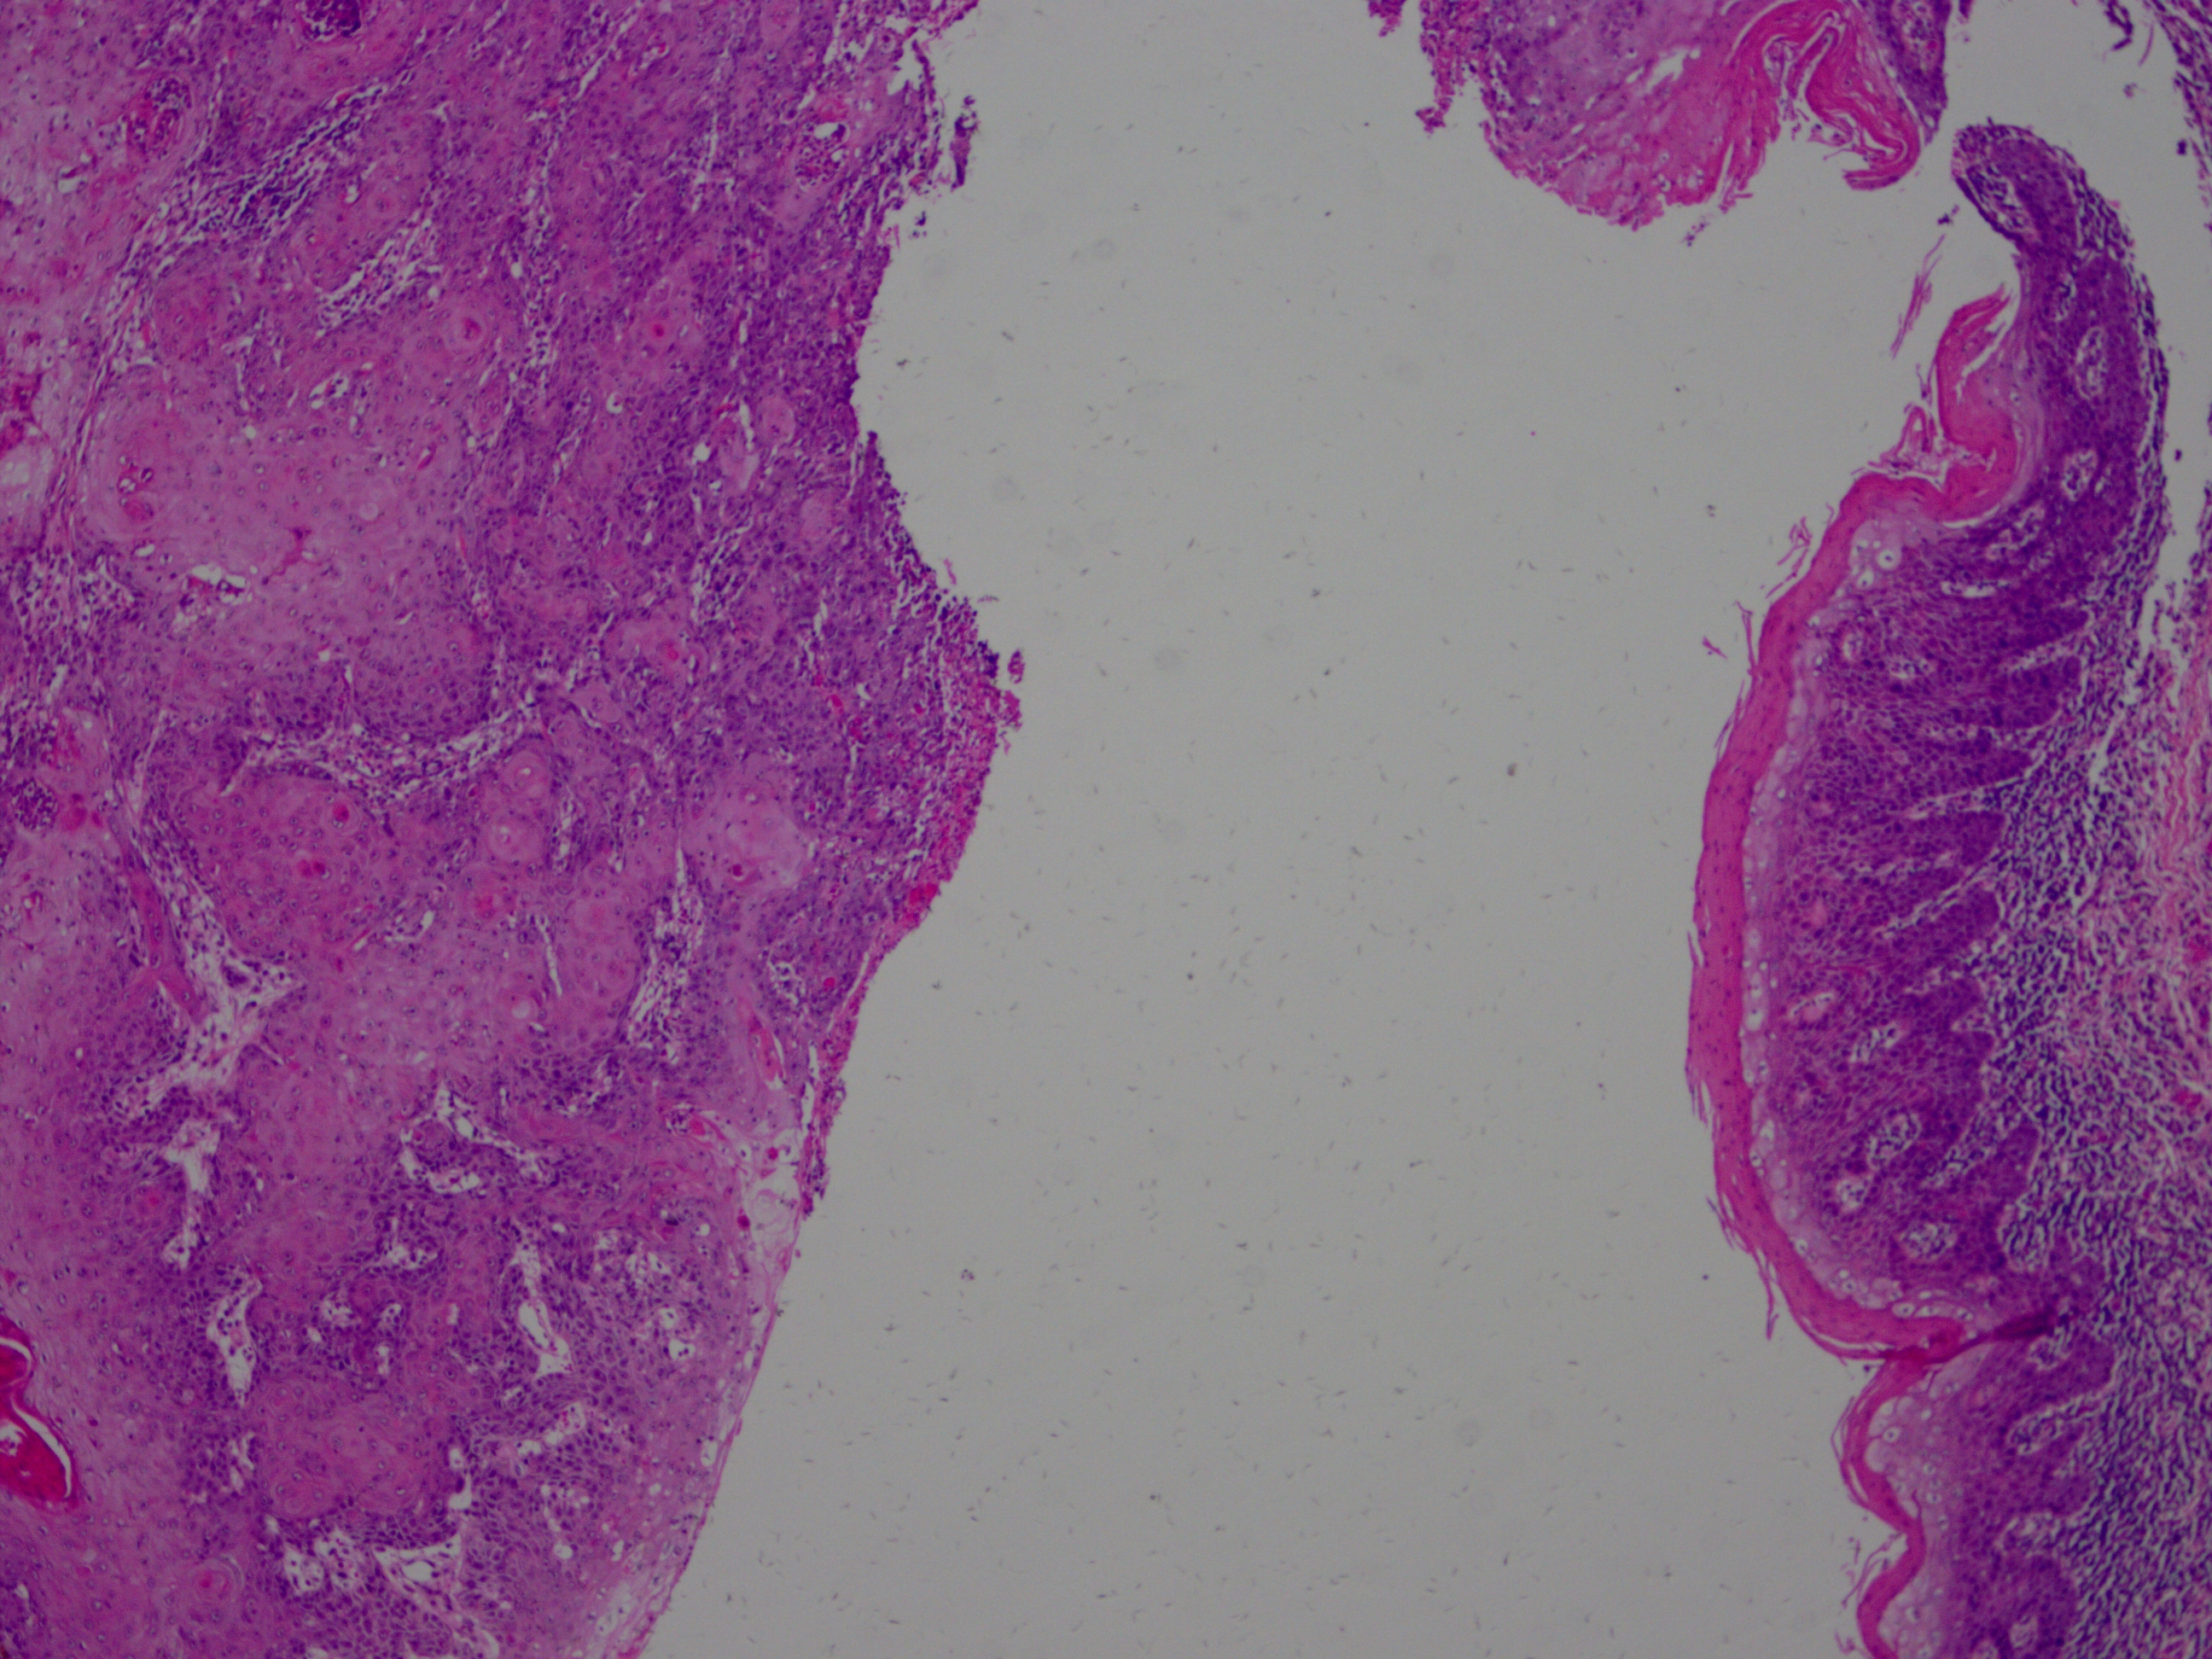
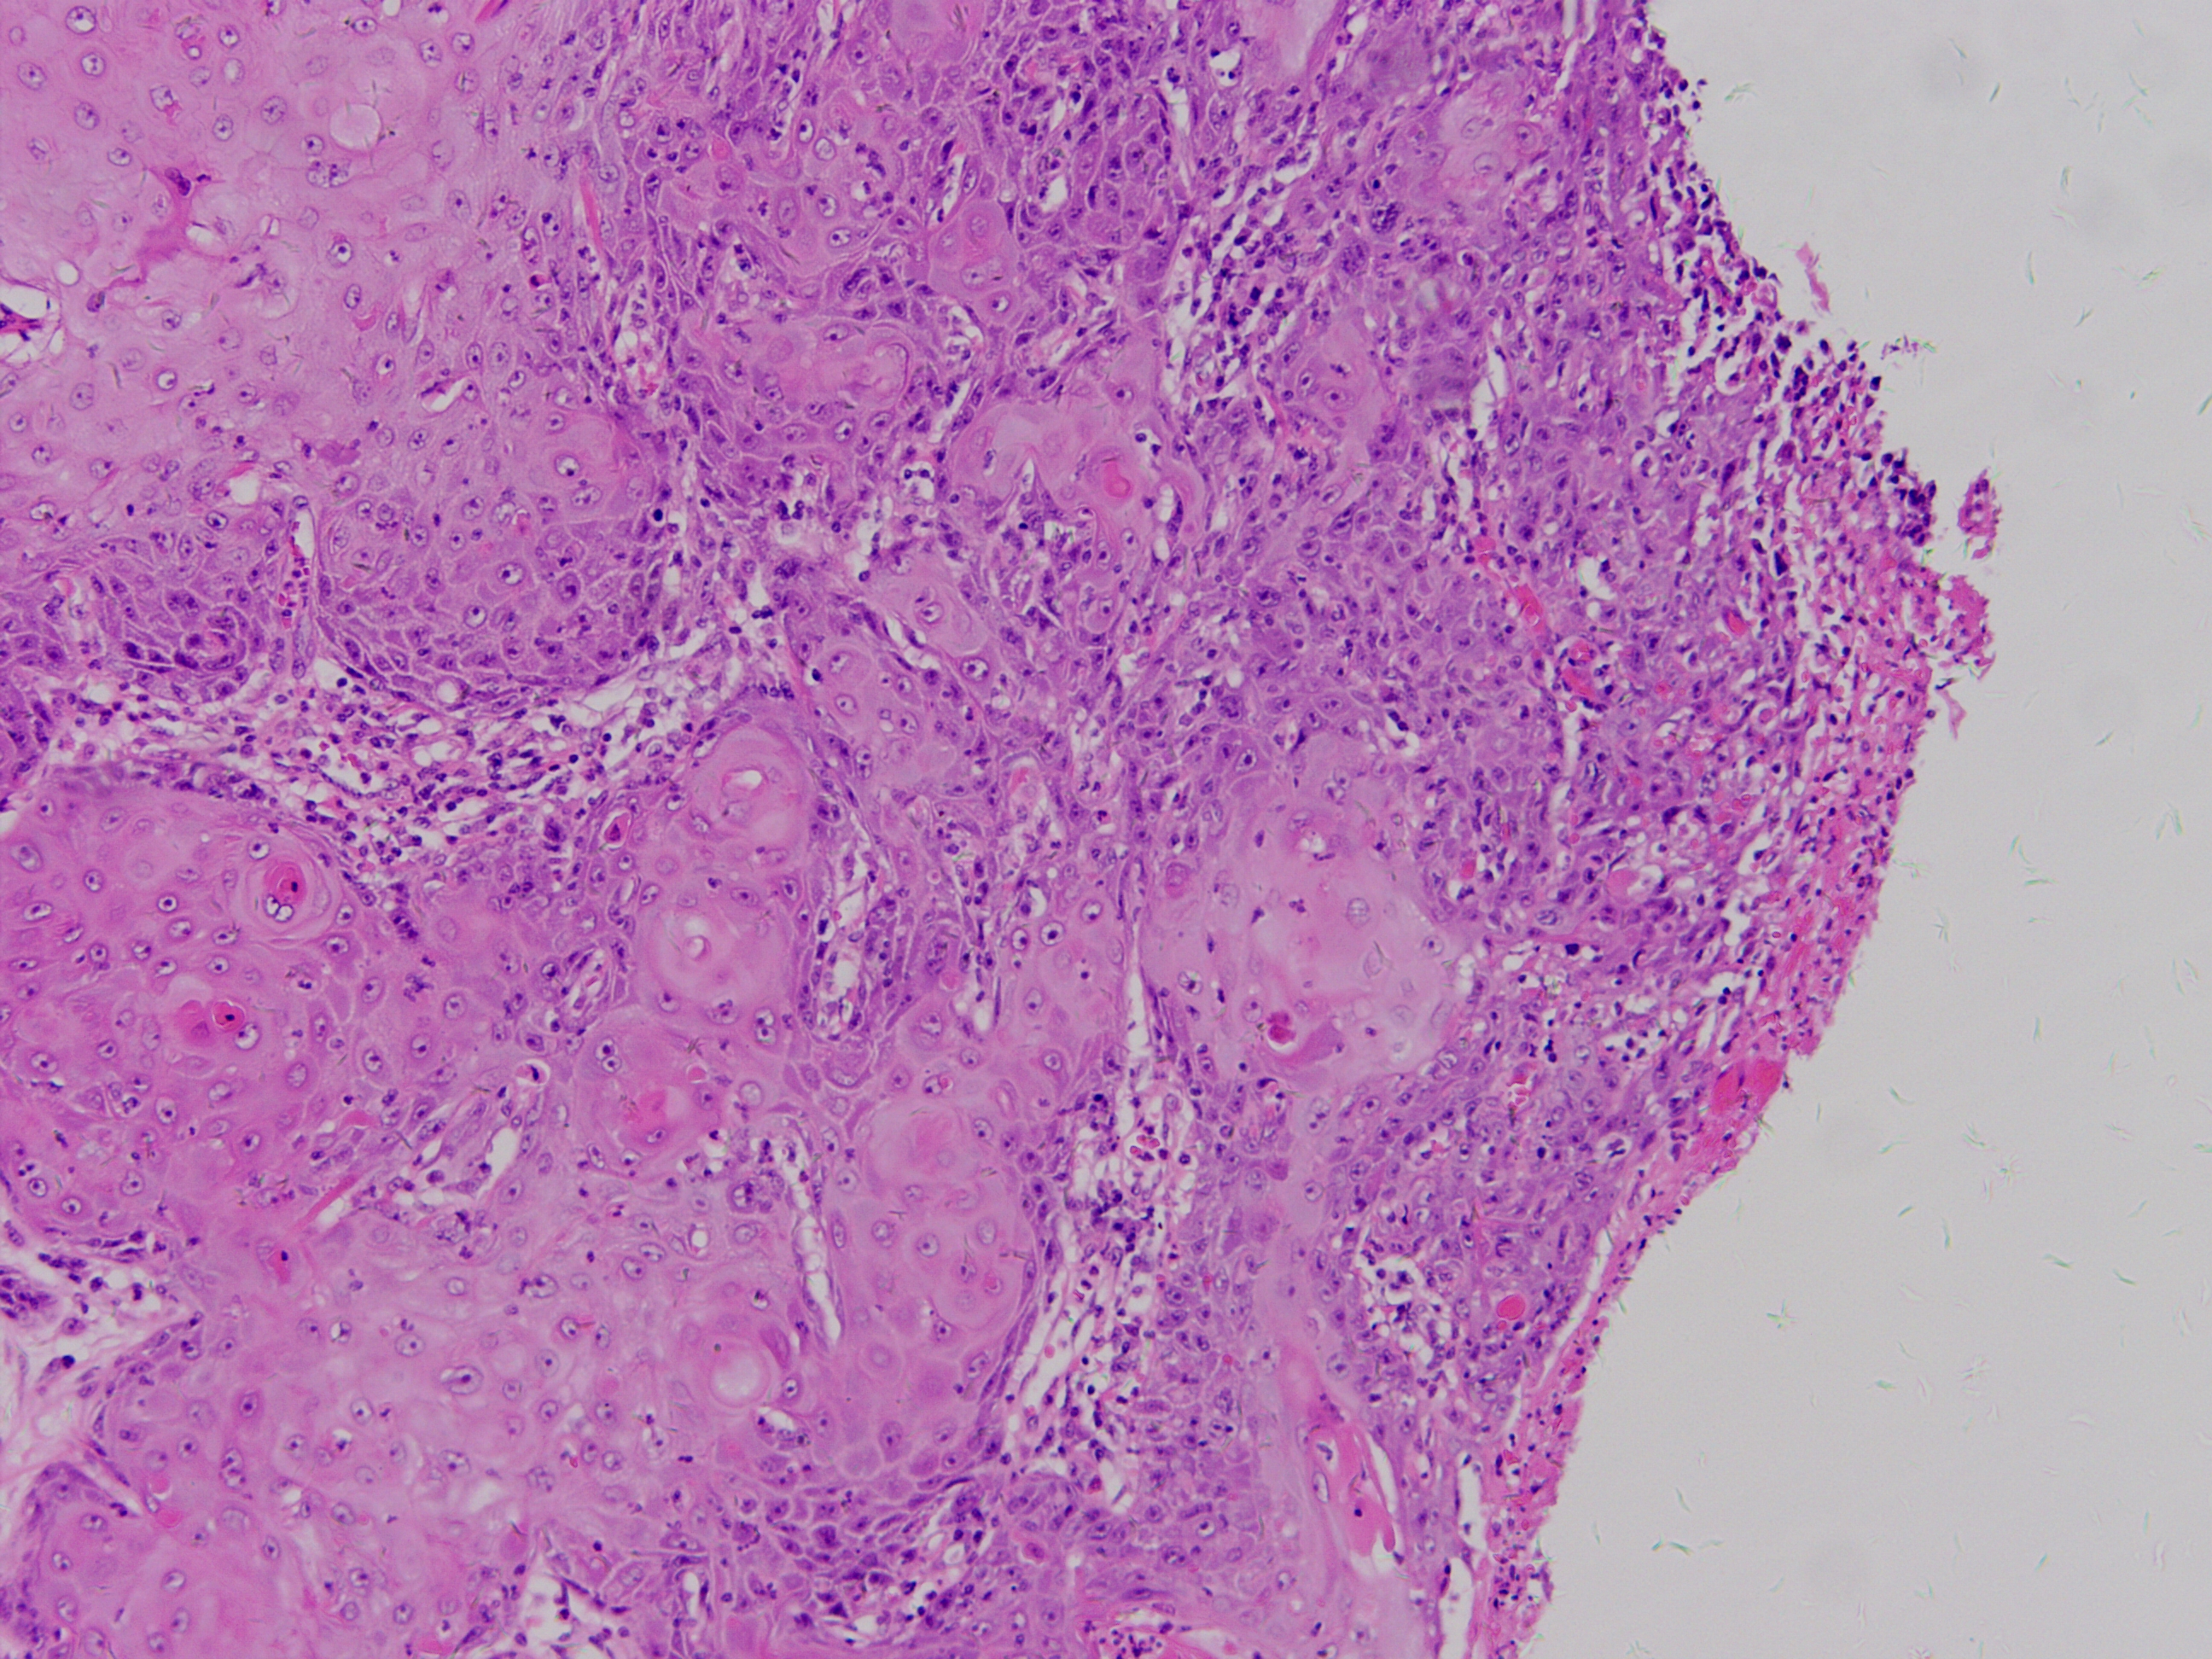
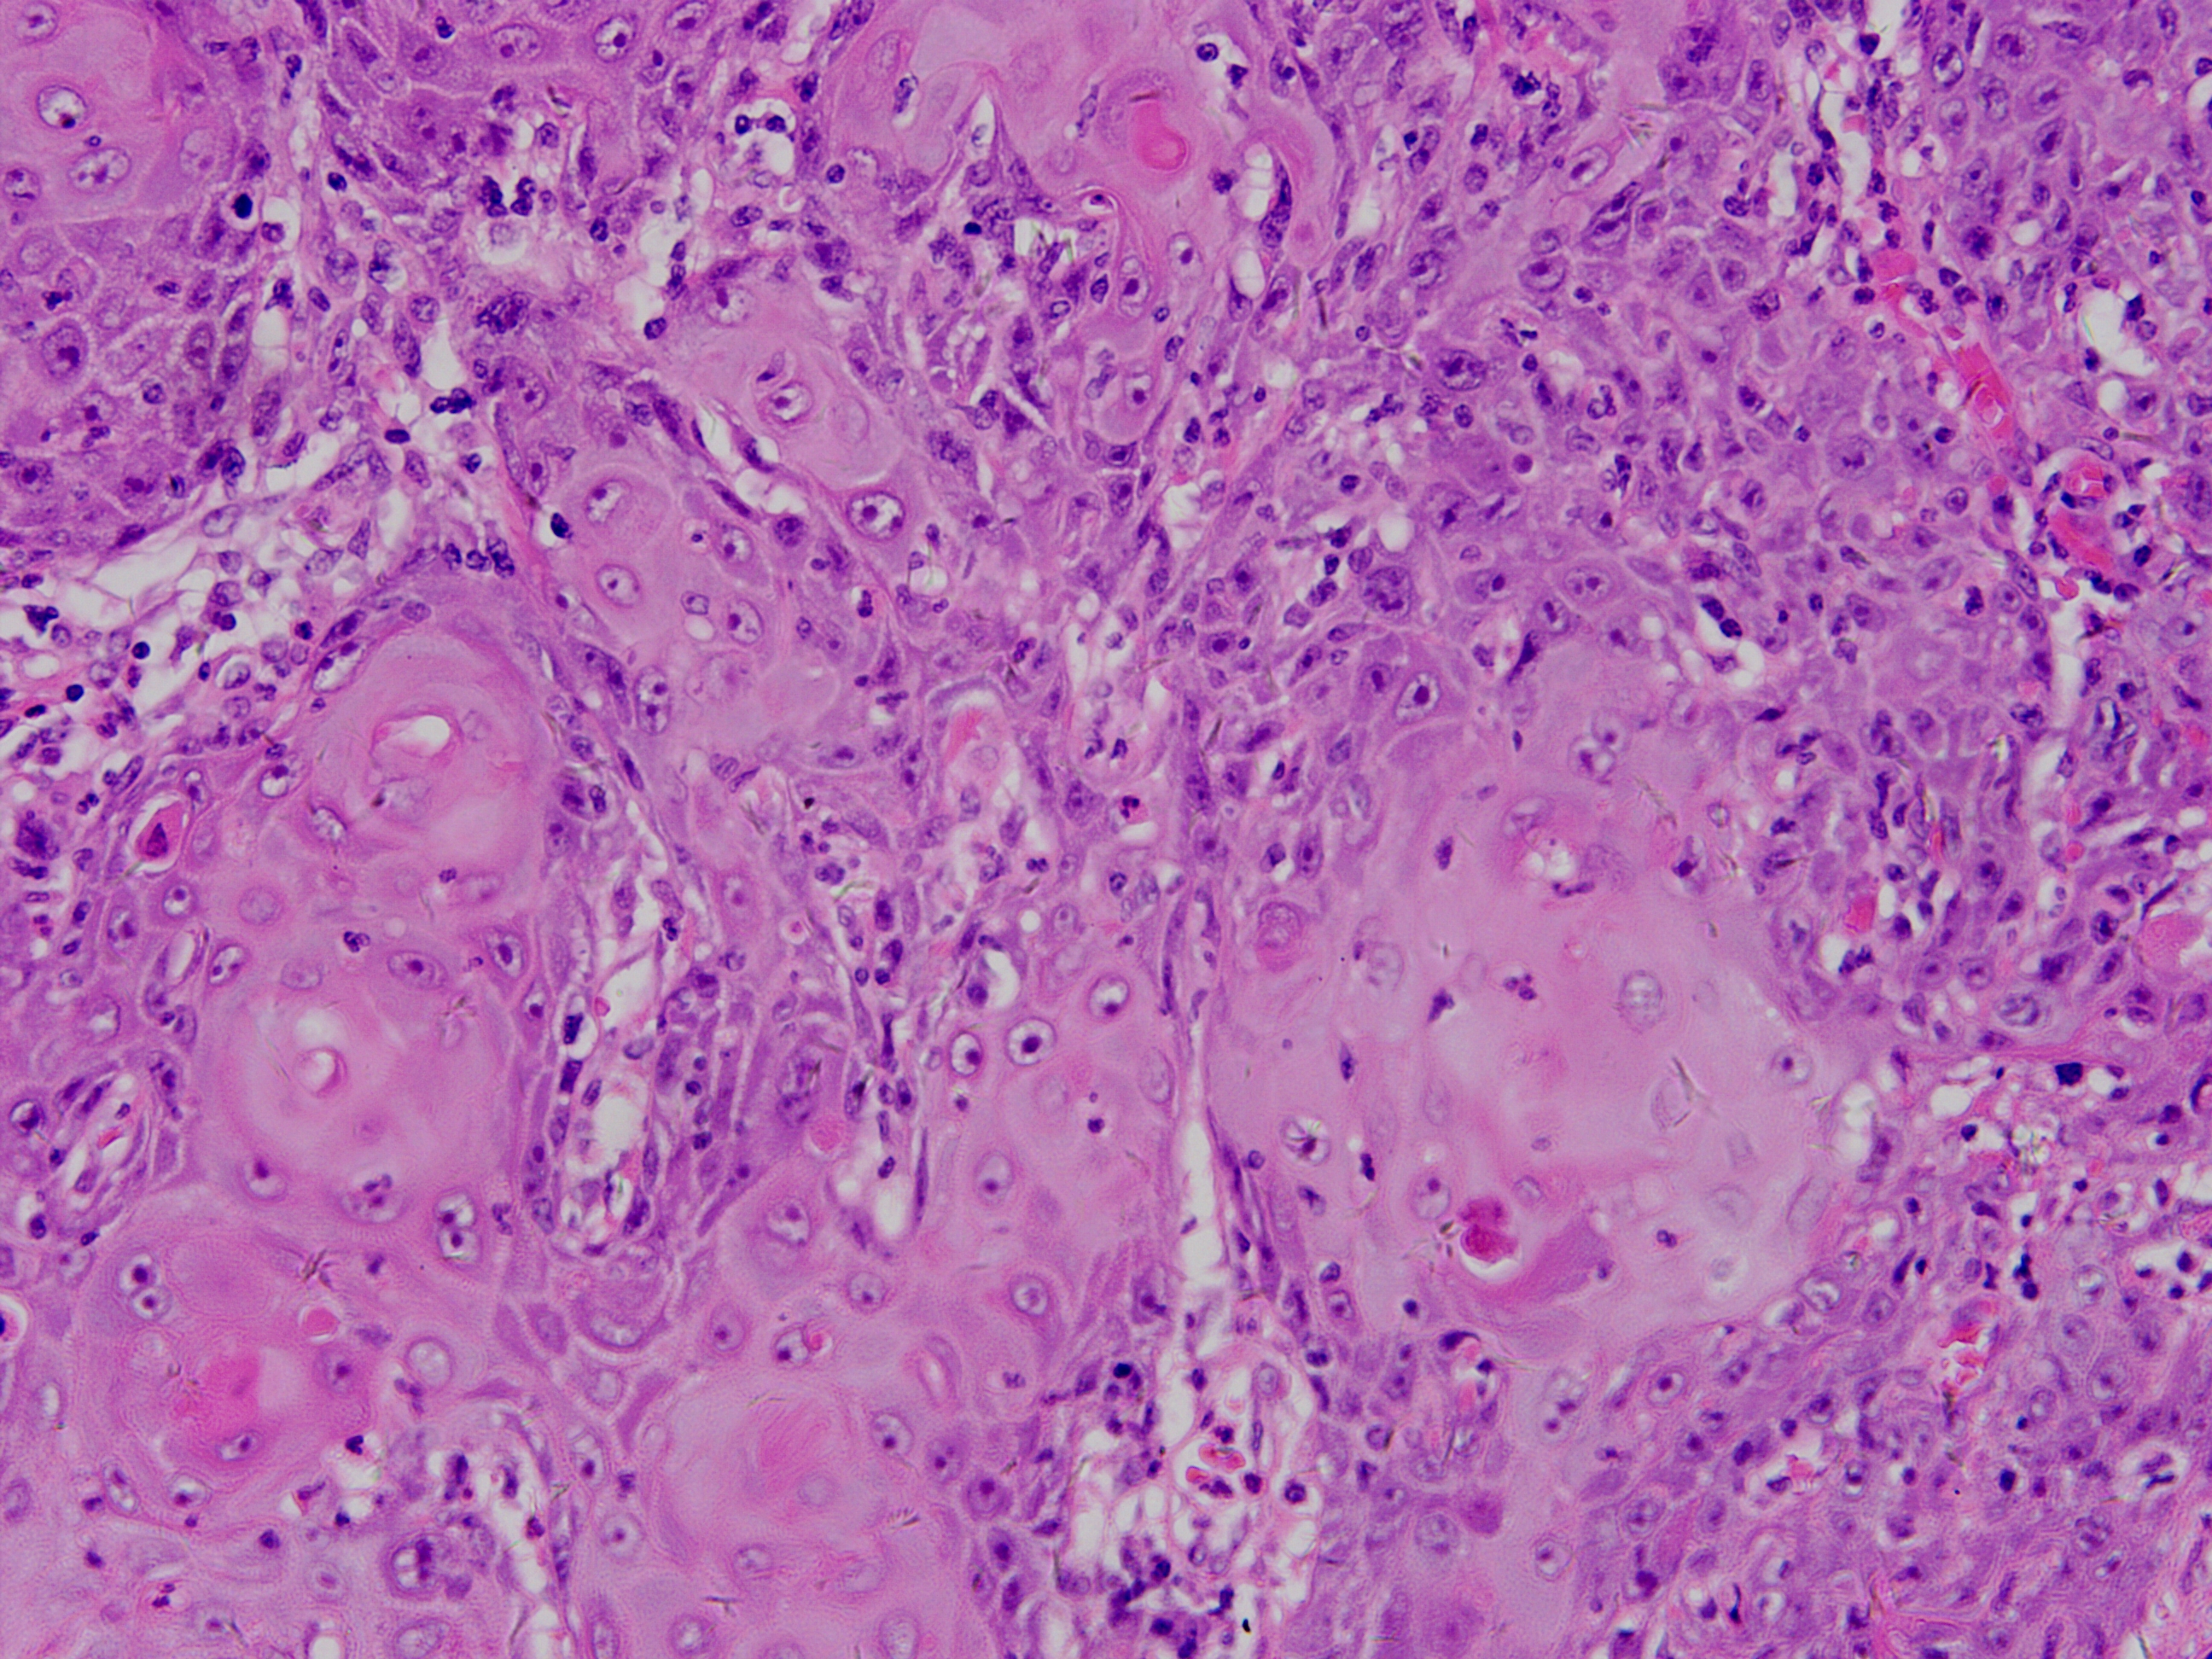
Light microscopy, hematoxylin and eosin stain, tissue from the gingiva or jaw. In view is the tumor at ×40, ×100 and ×200, in that order.
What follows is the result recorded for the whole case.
Diagnosis: oral squamous cell carcinoma
Differentiation: moderately differentiated